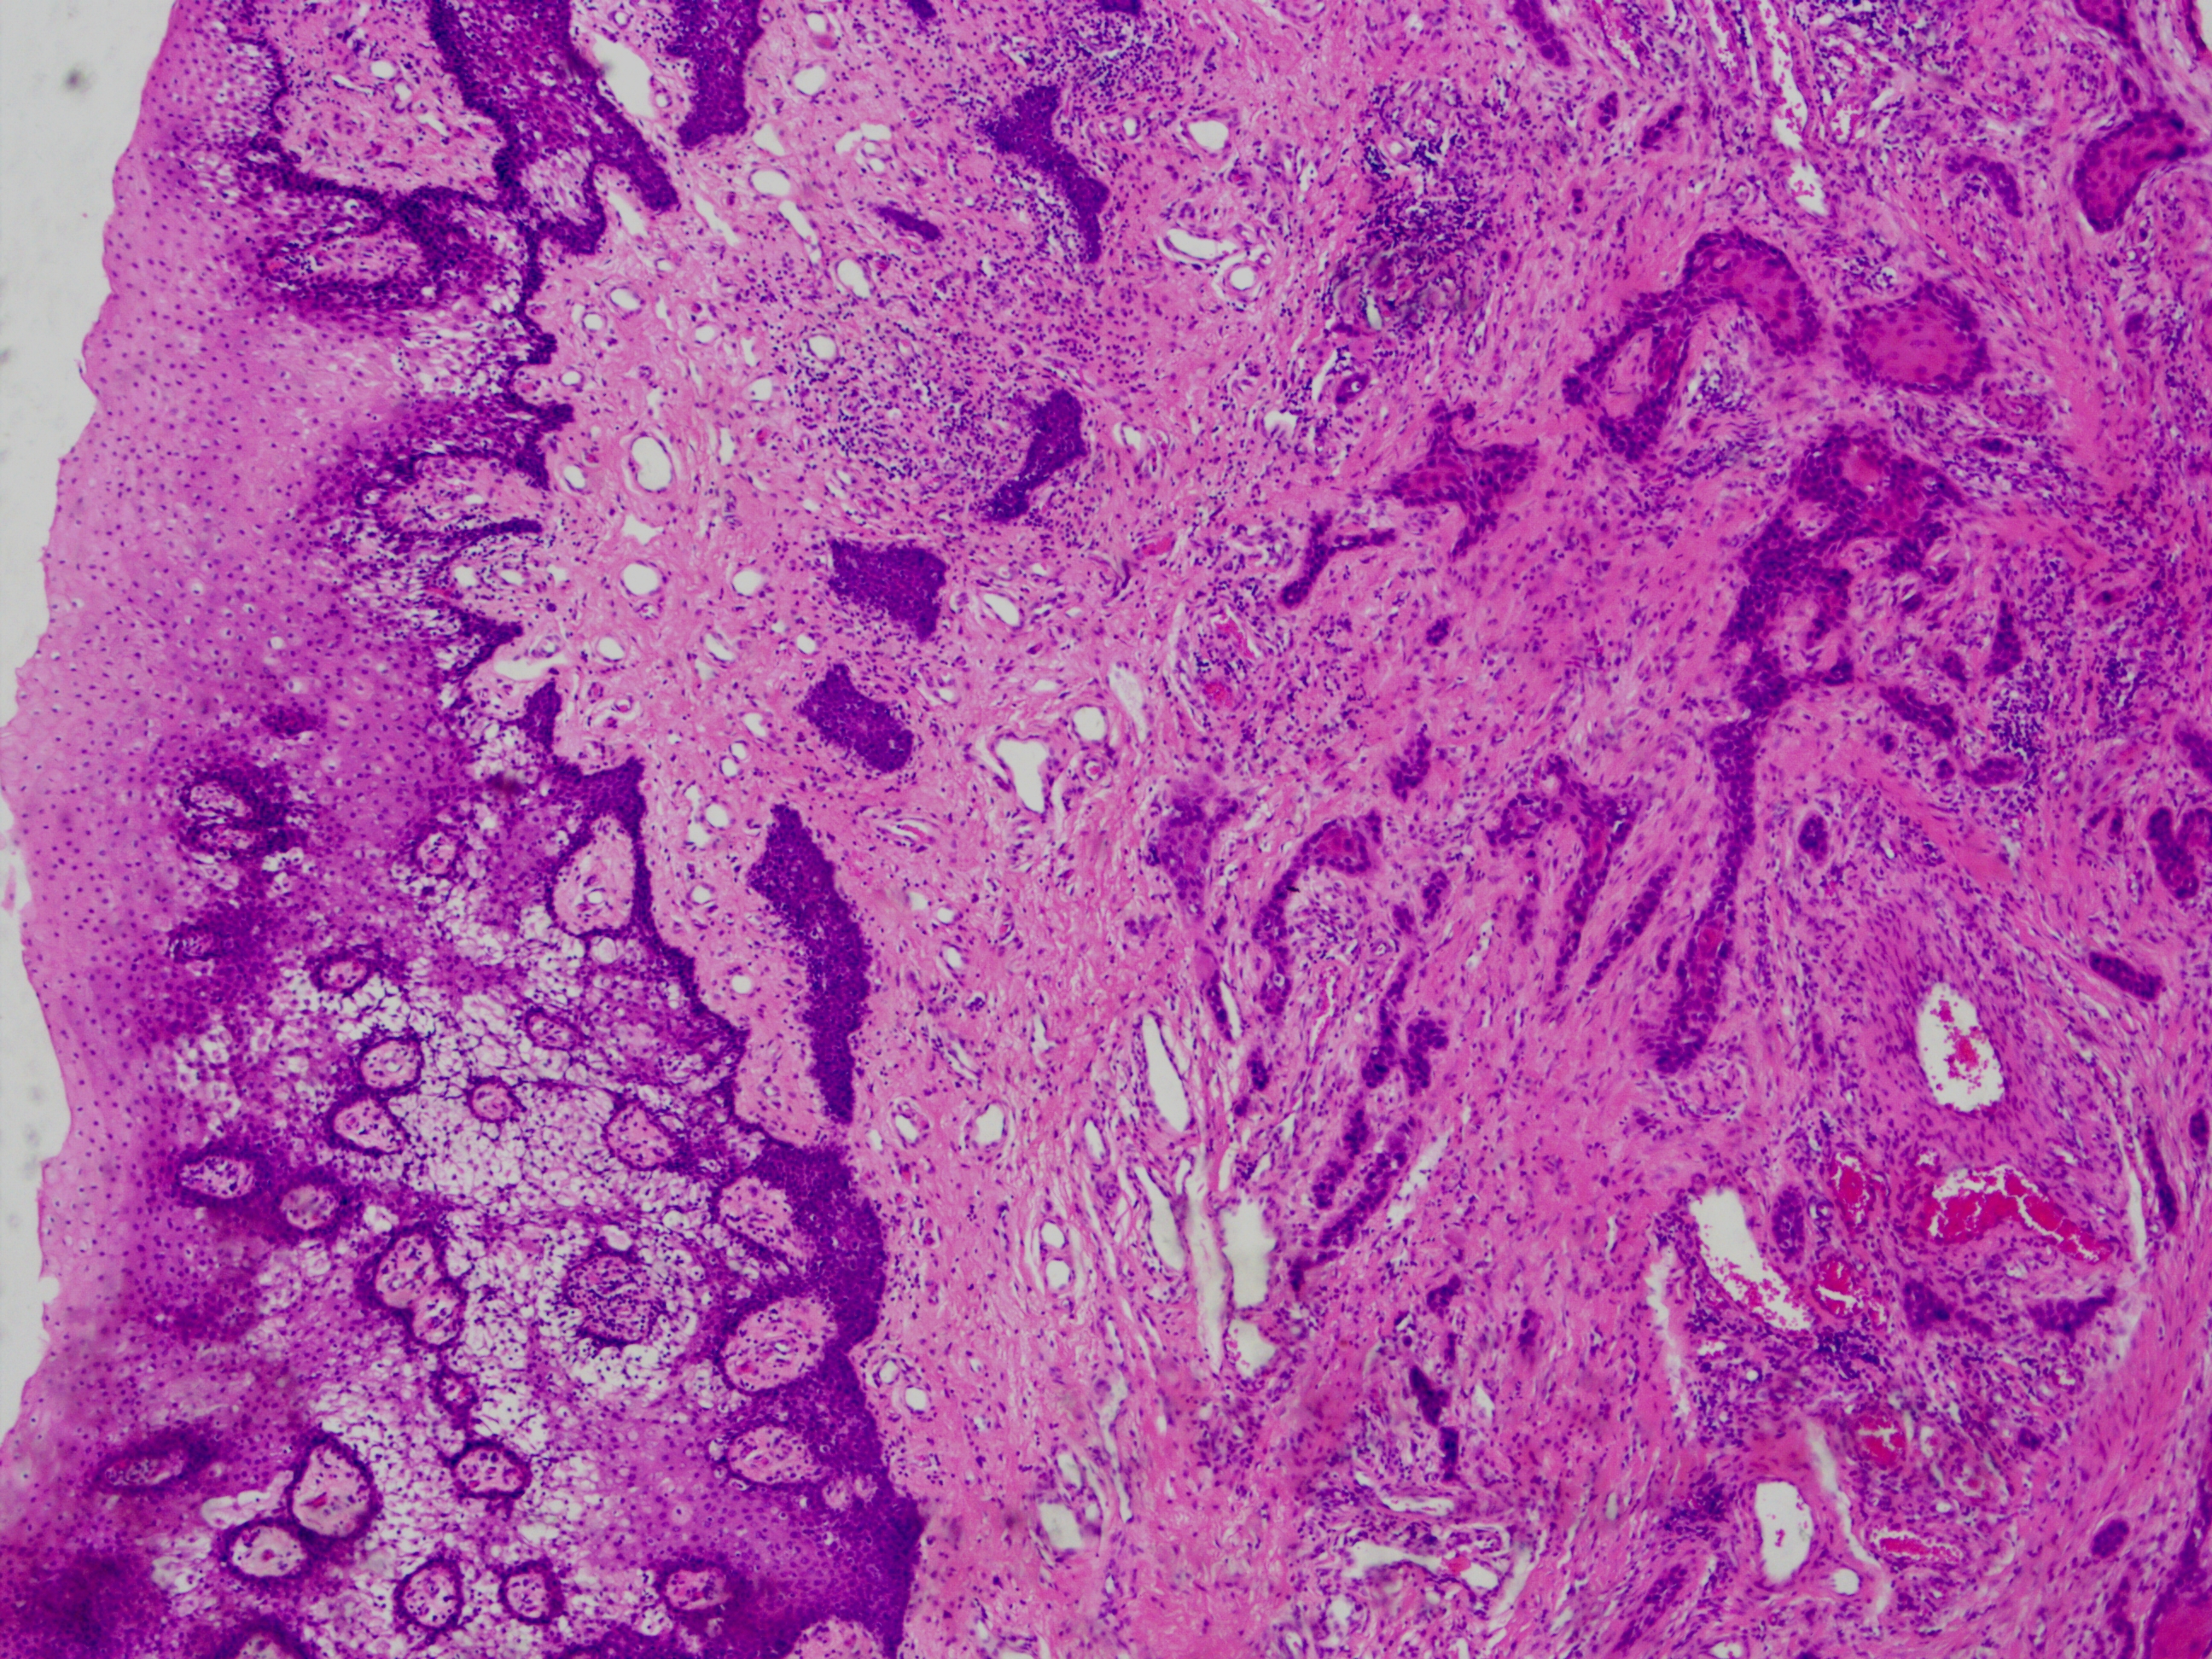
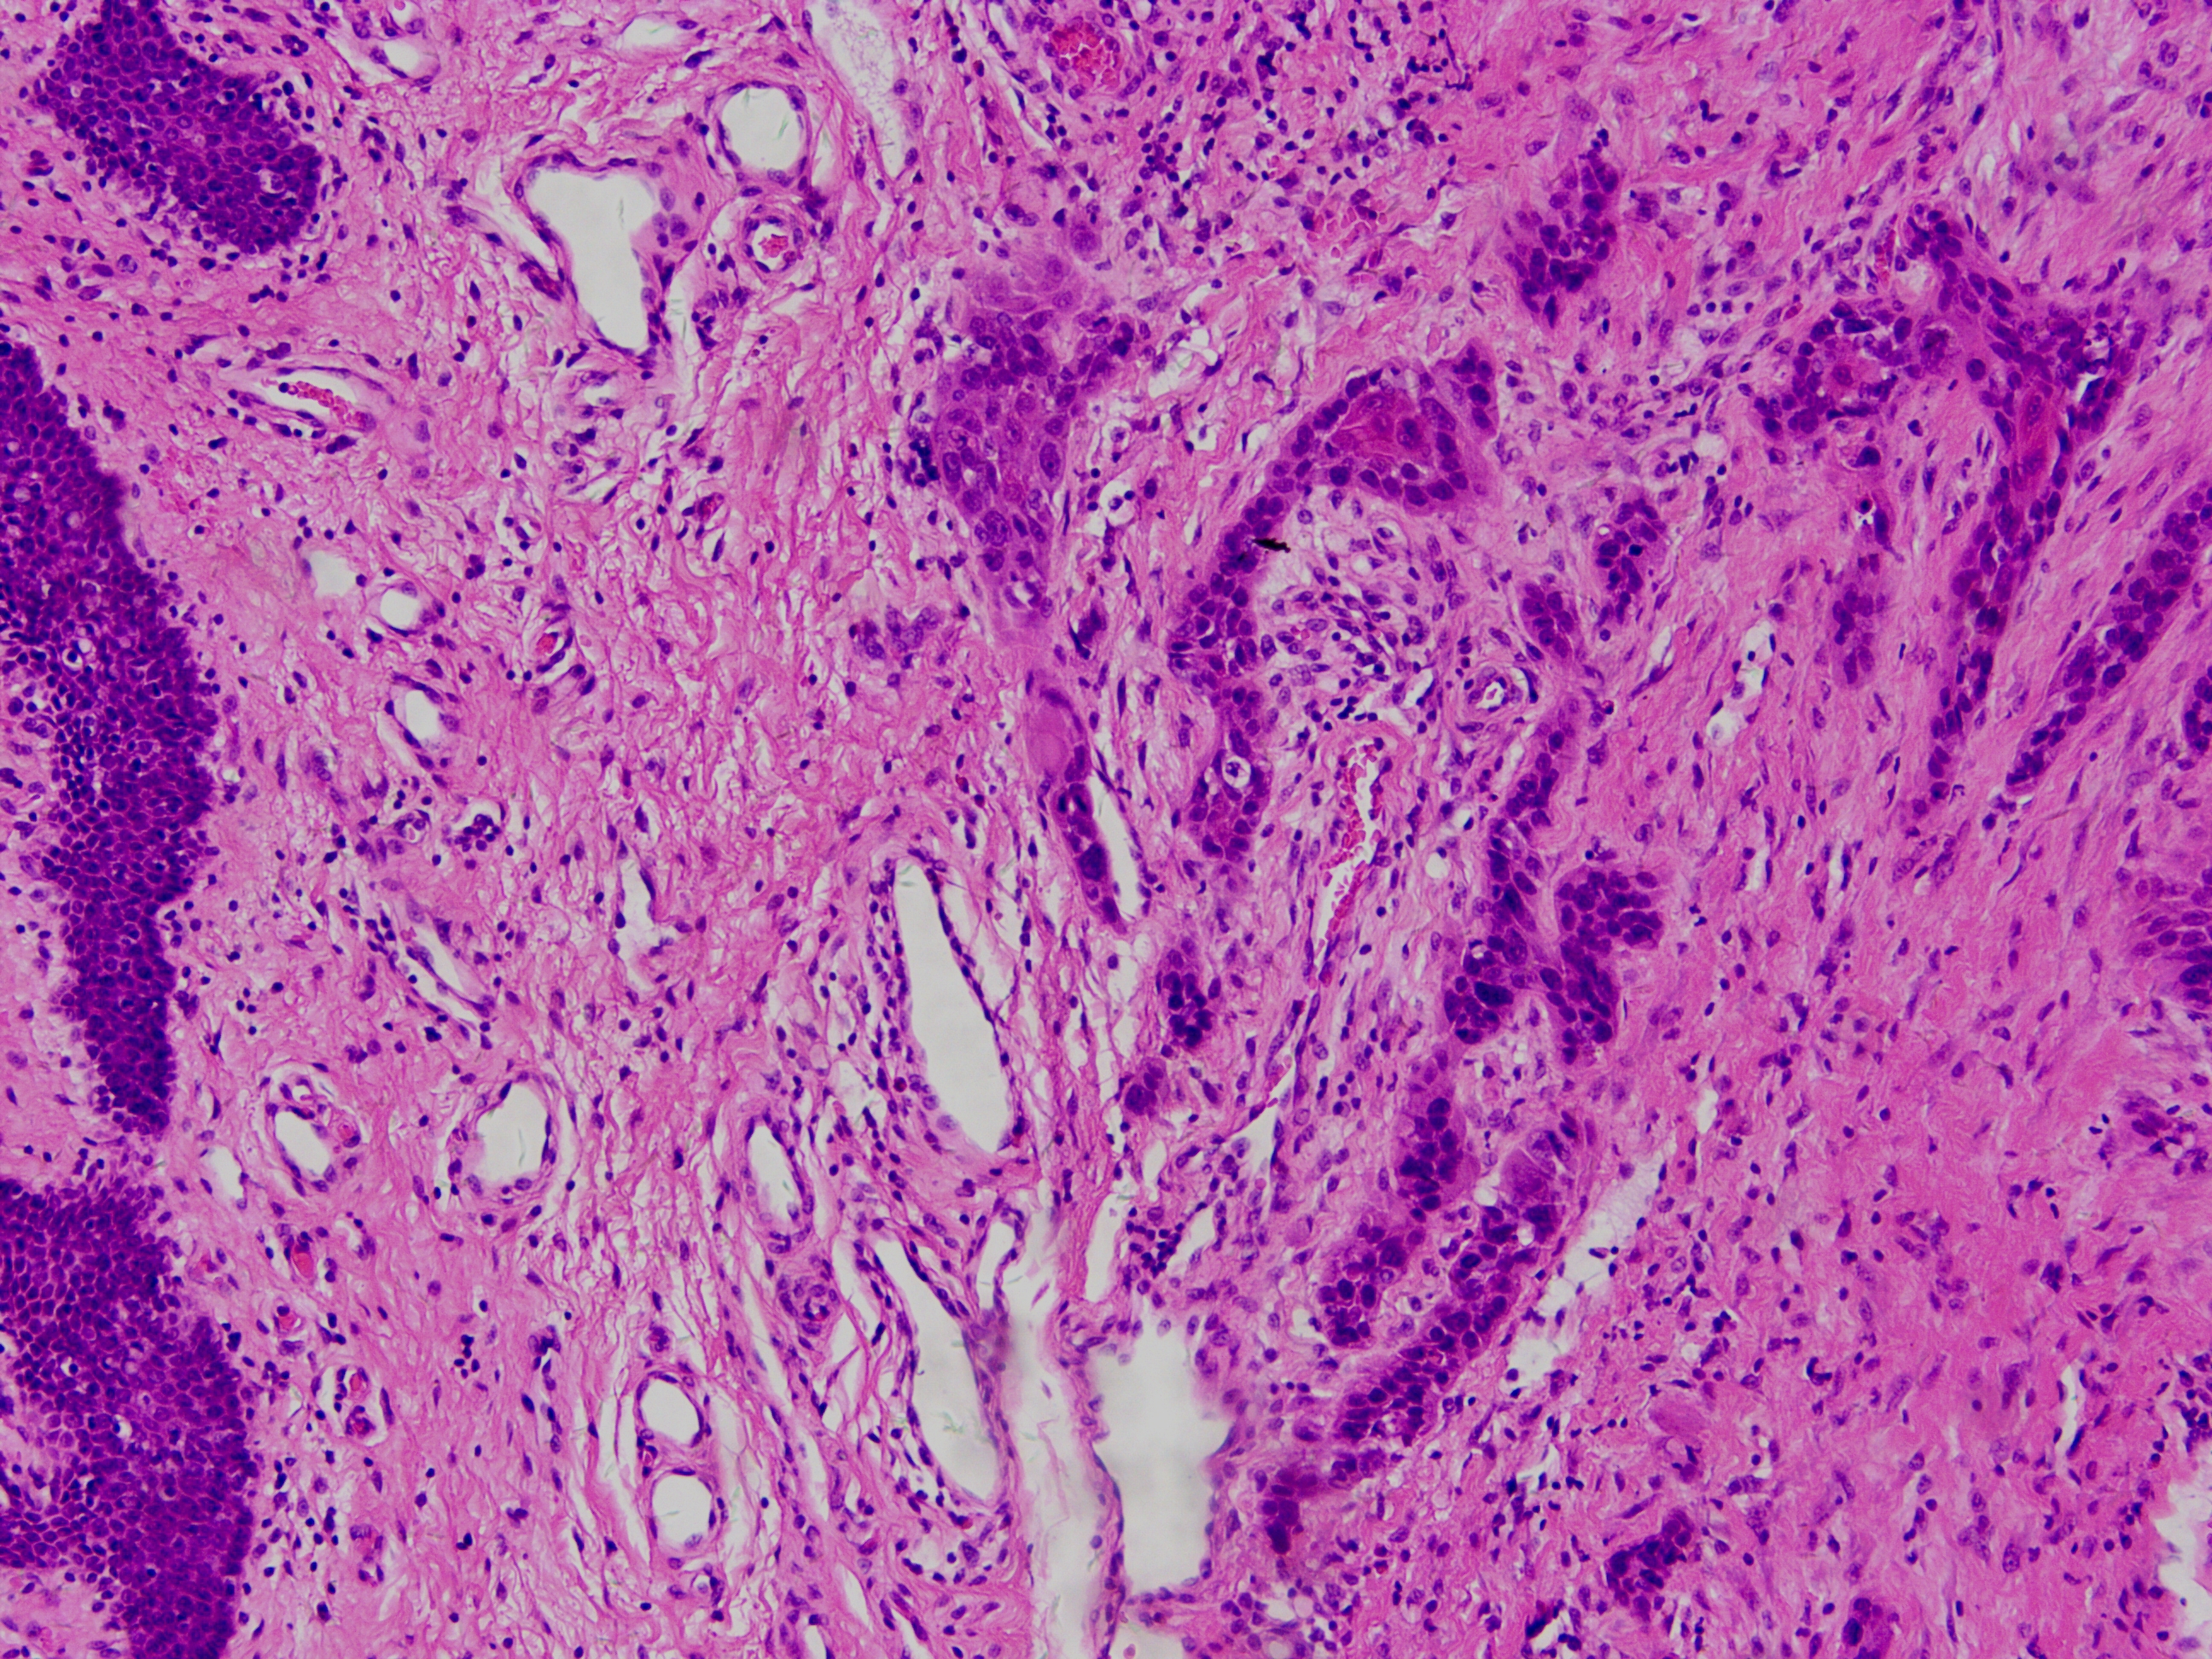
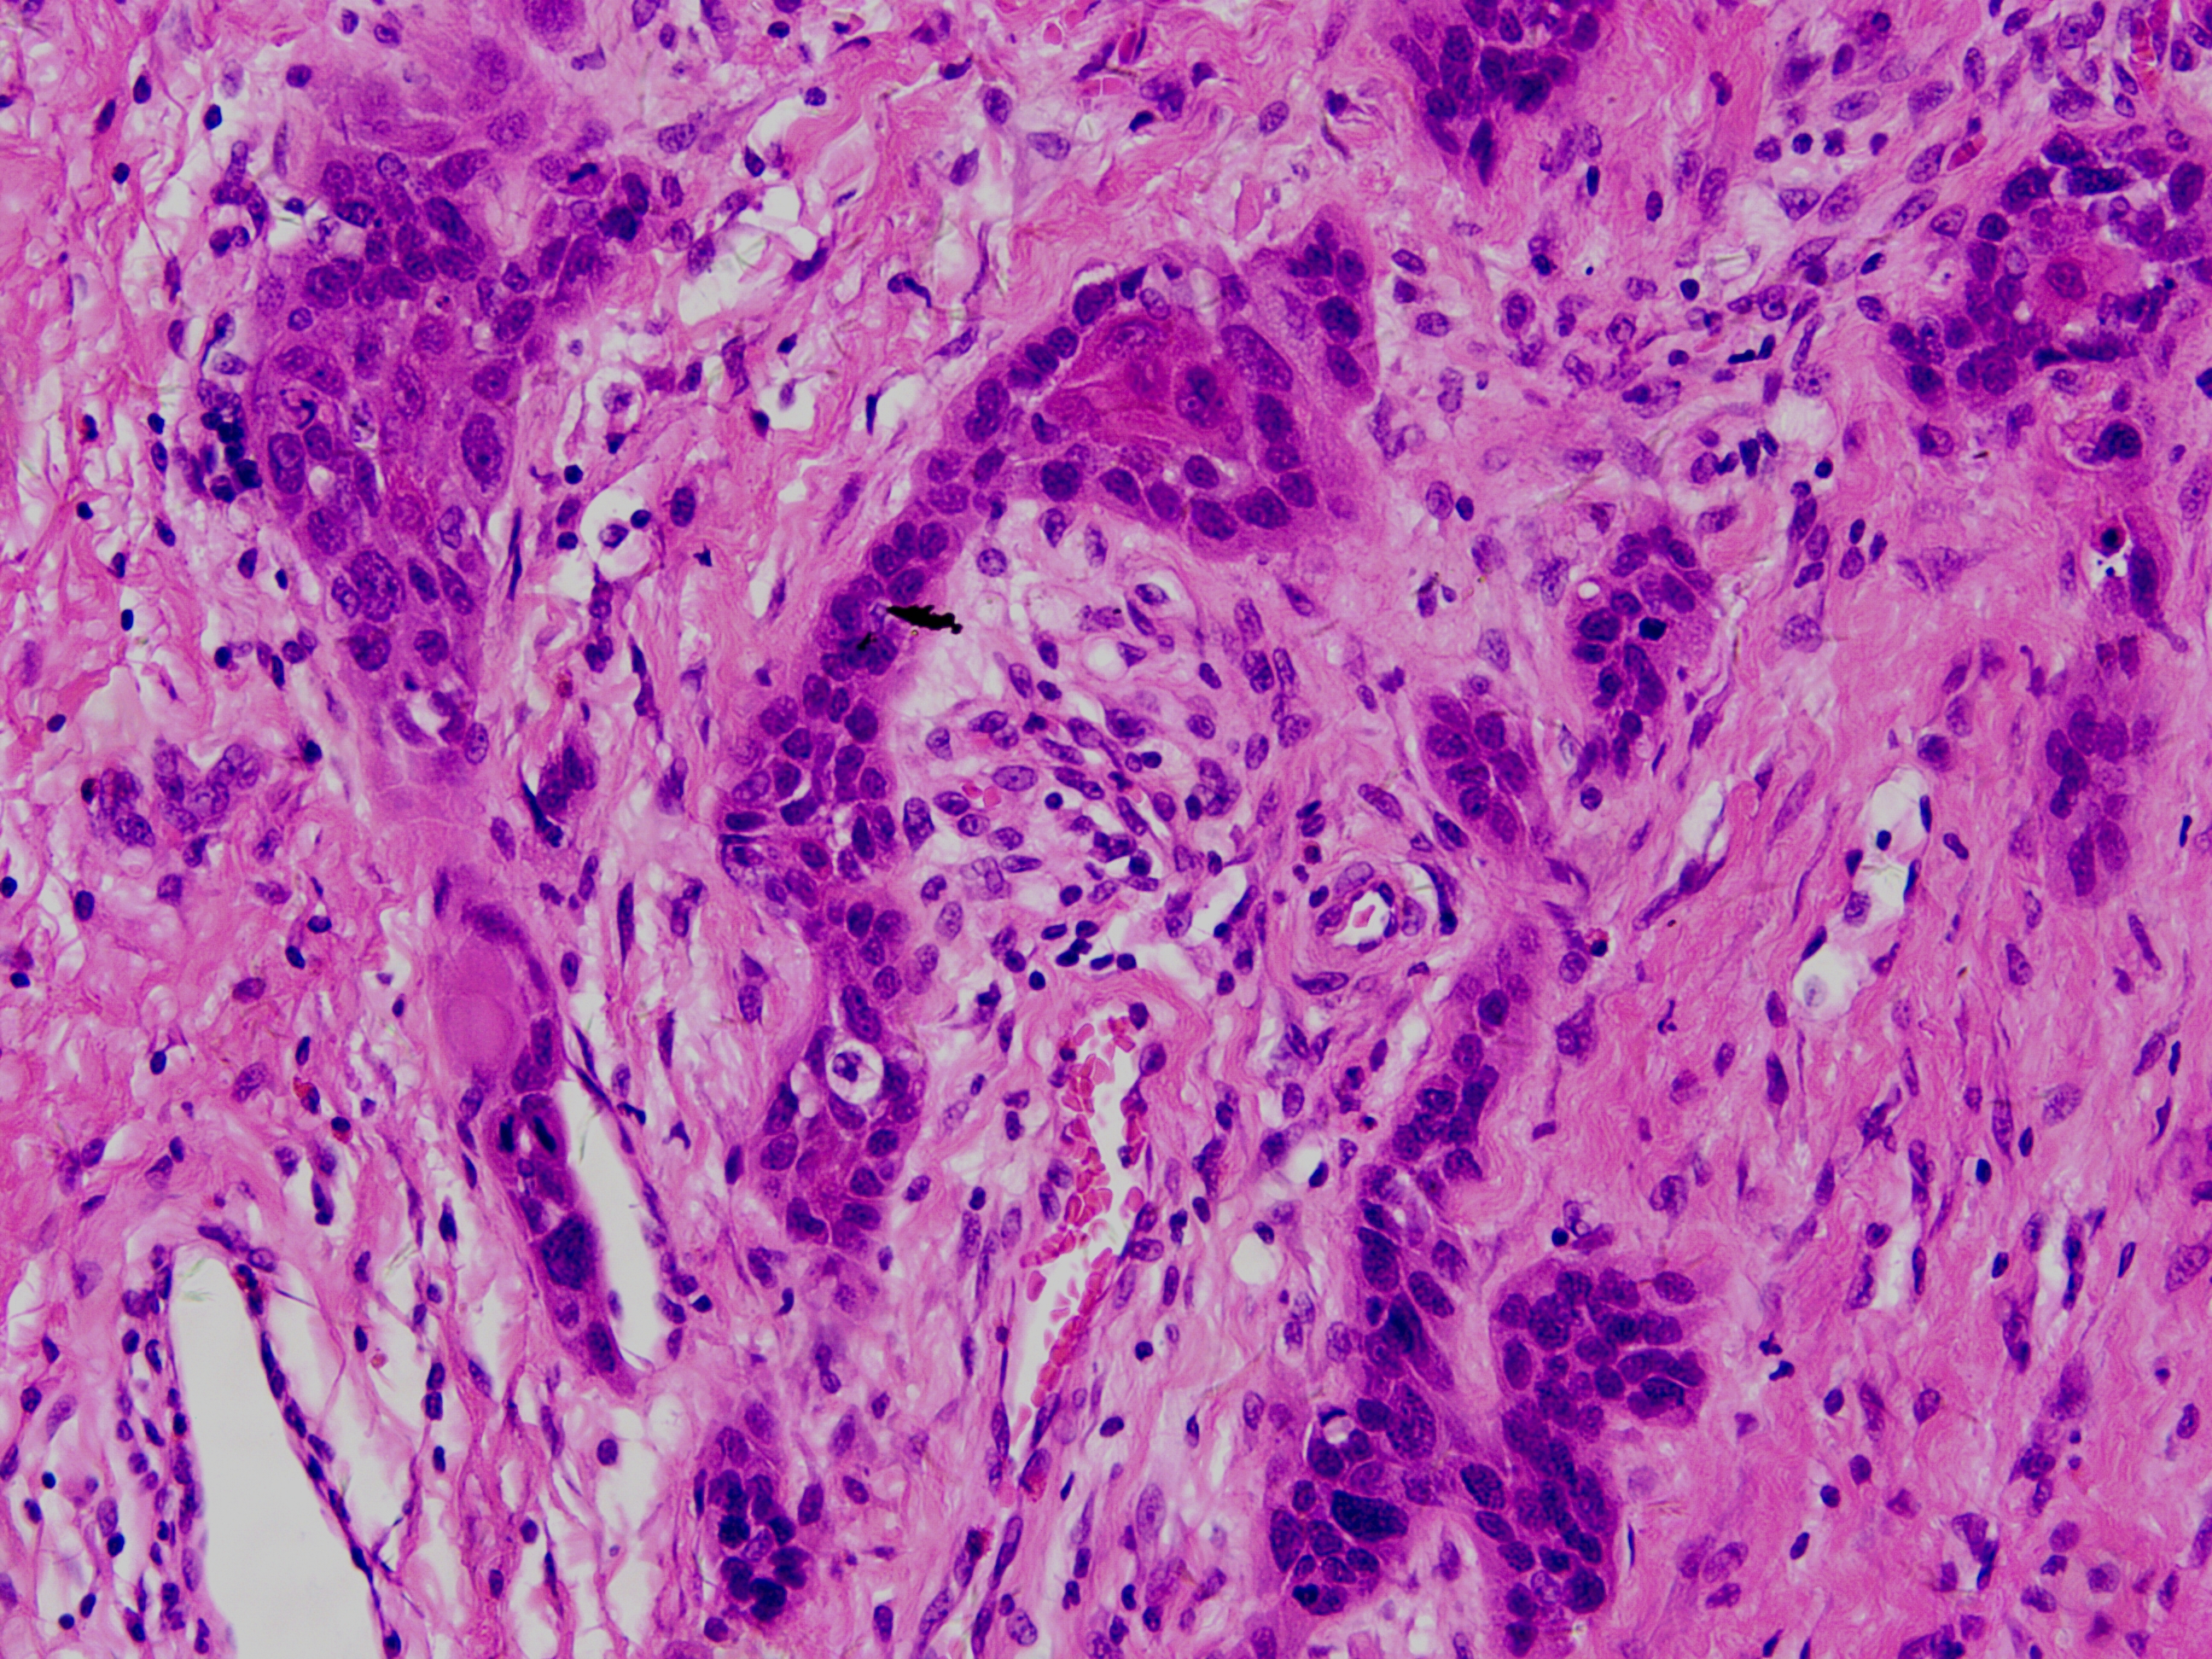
Three views of one area at ×40, ×100 and ×200, in that order: a lesion removed from the gingiva or jaw, stained with H&E, showing the tumor.
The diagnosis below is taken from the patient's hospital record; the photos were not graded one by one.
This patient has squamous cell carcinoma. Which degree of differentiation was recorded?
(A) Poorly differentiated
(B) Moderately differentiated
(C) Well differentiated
Moderately differentiated (option B).